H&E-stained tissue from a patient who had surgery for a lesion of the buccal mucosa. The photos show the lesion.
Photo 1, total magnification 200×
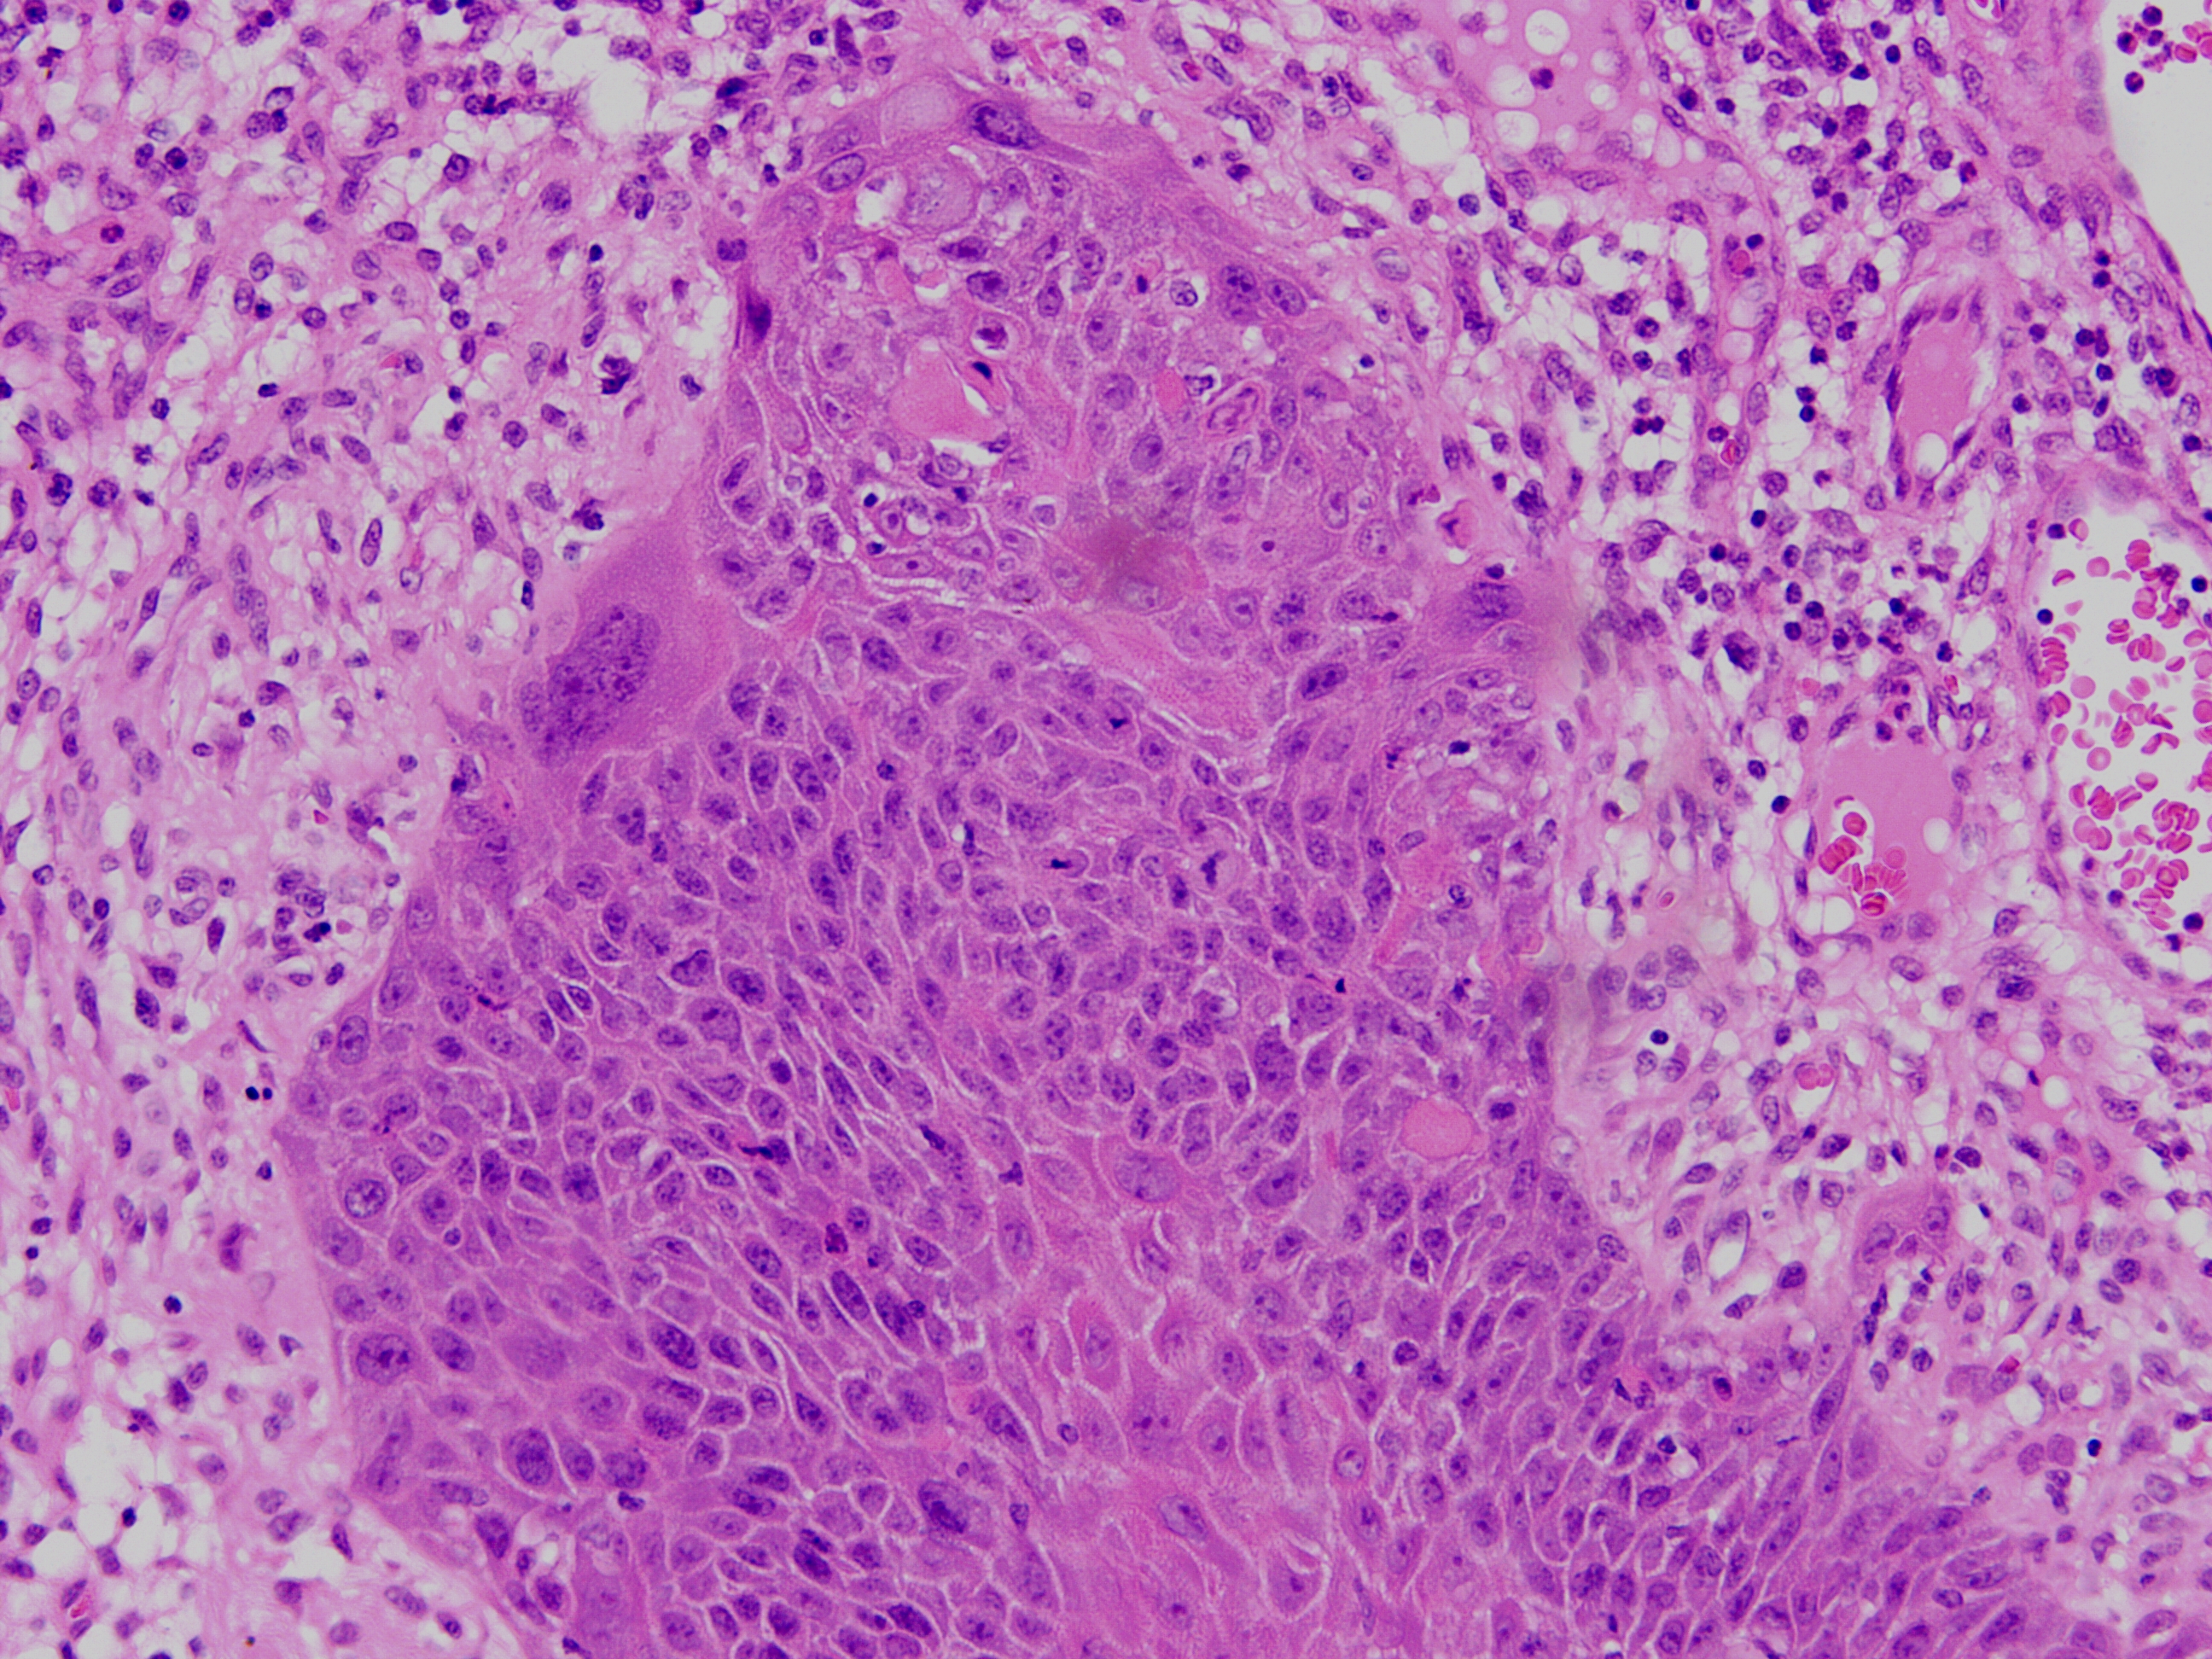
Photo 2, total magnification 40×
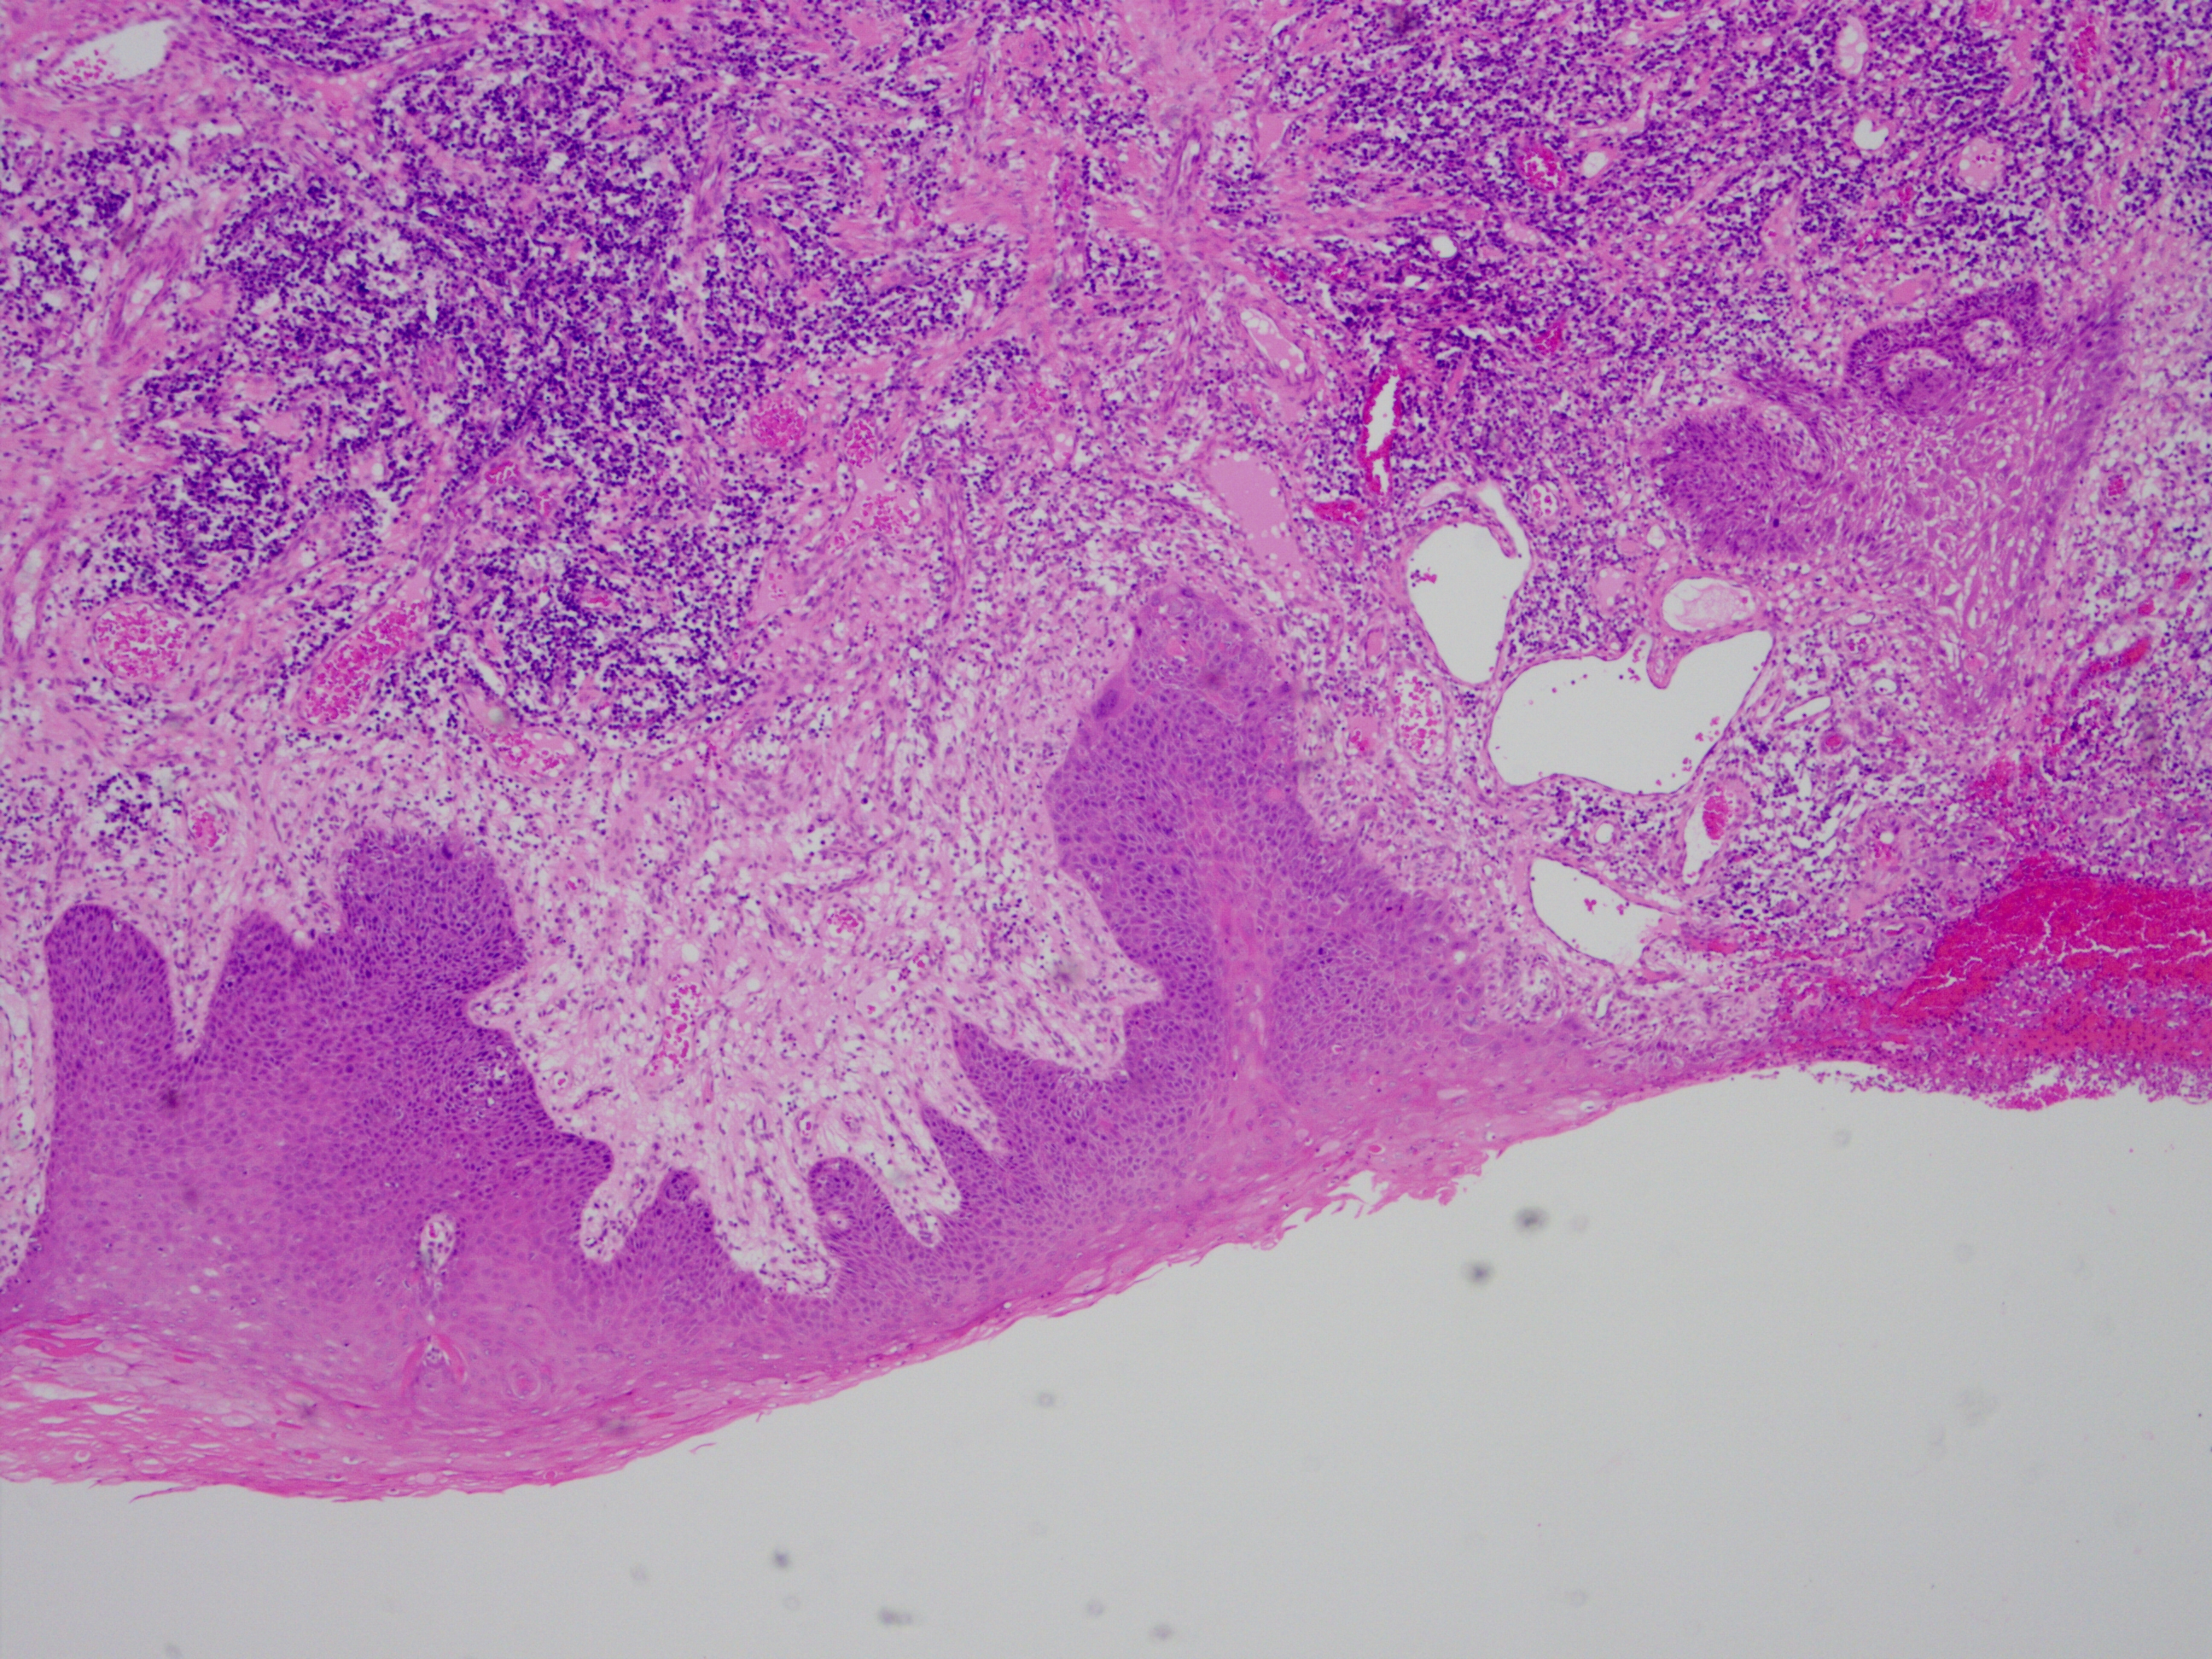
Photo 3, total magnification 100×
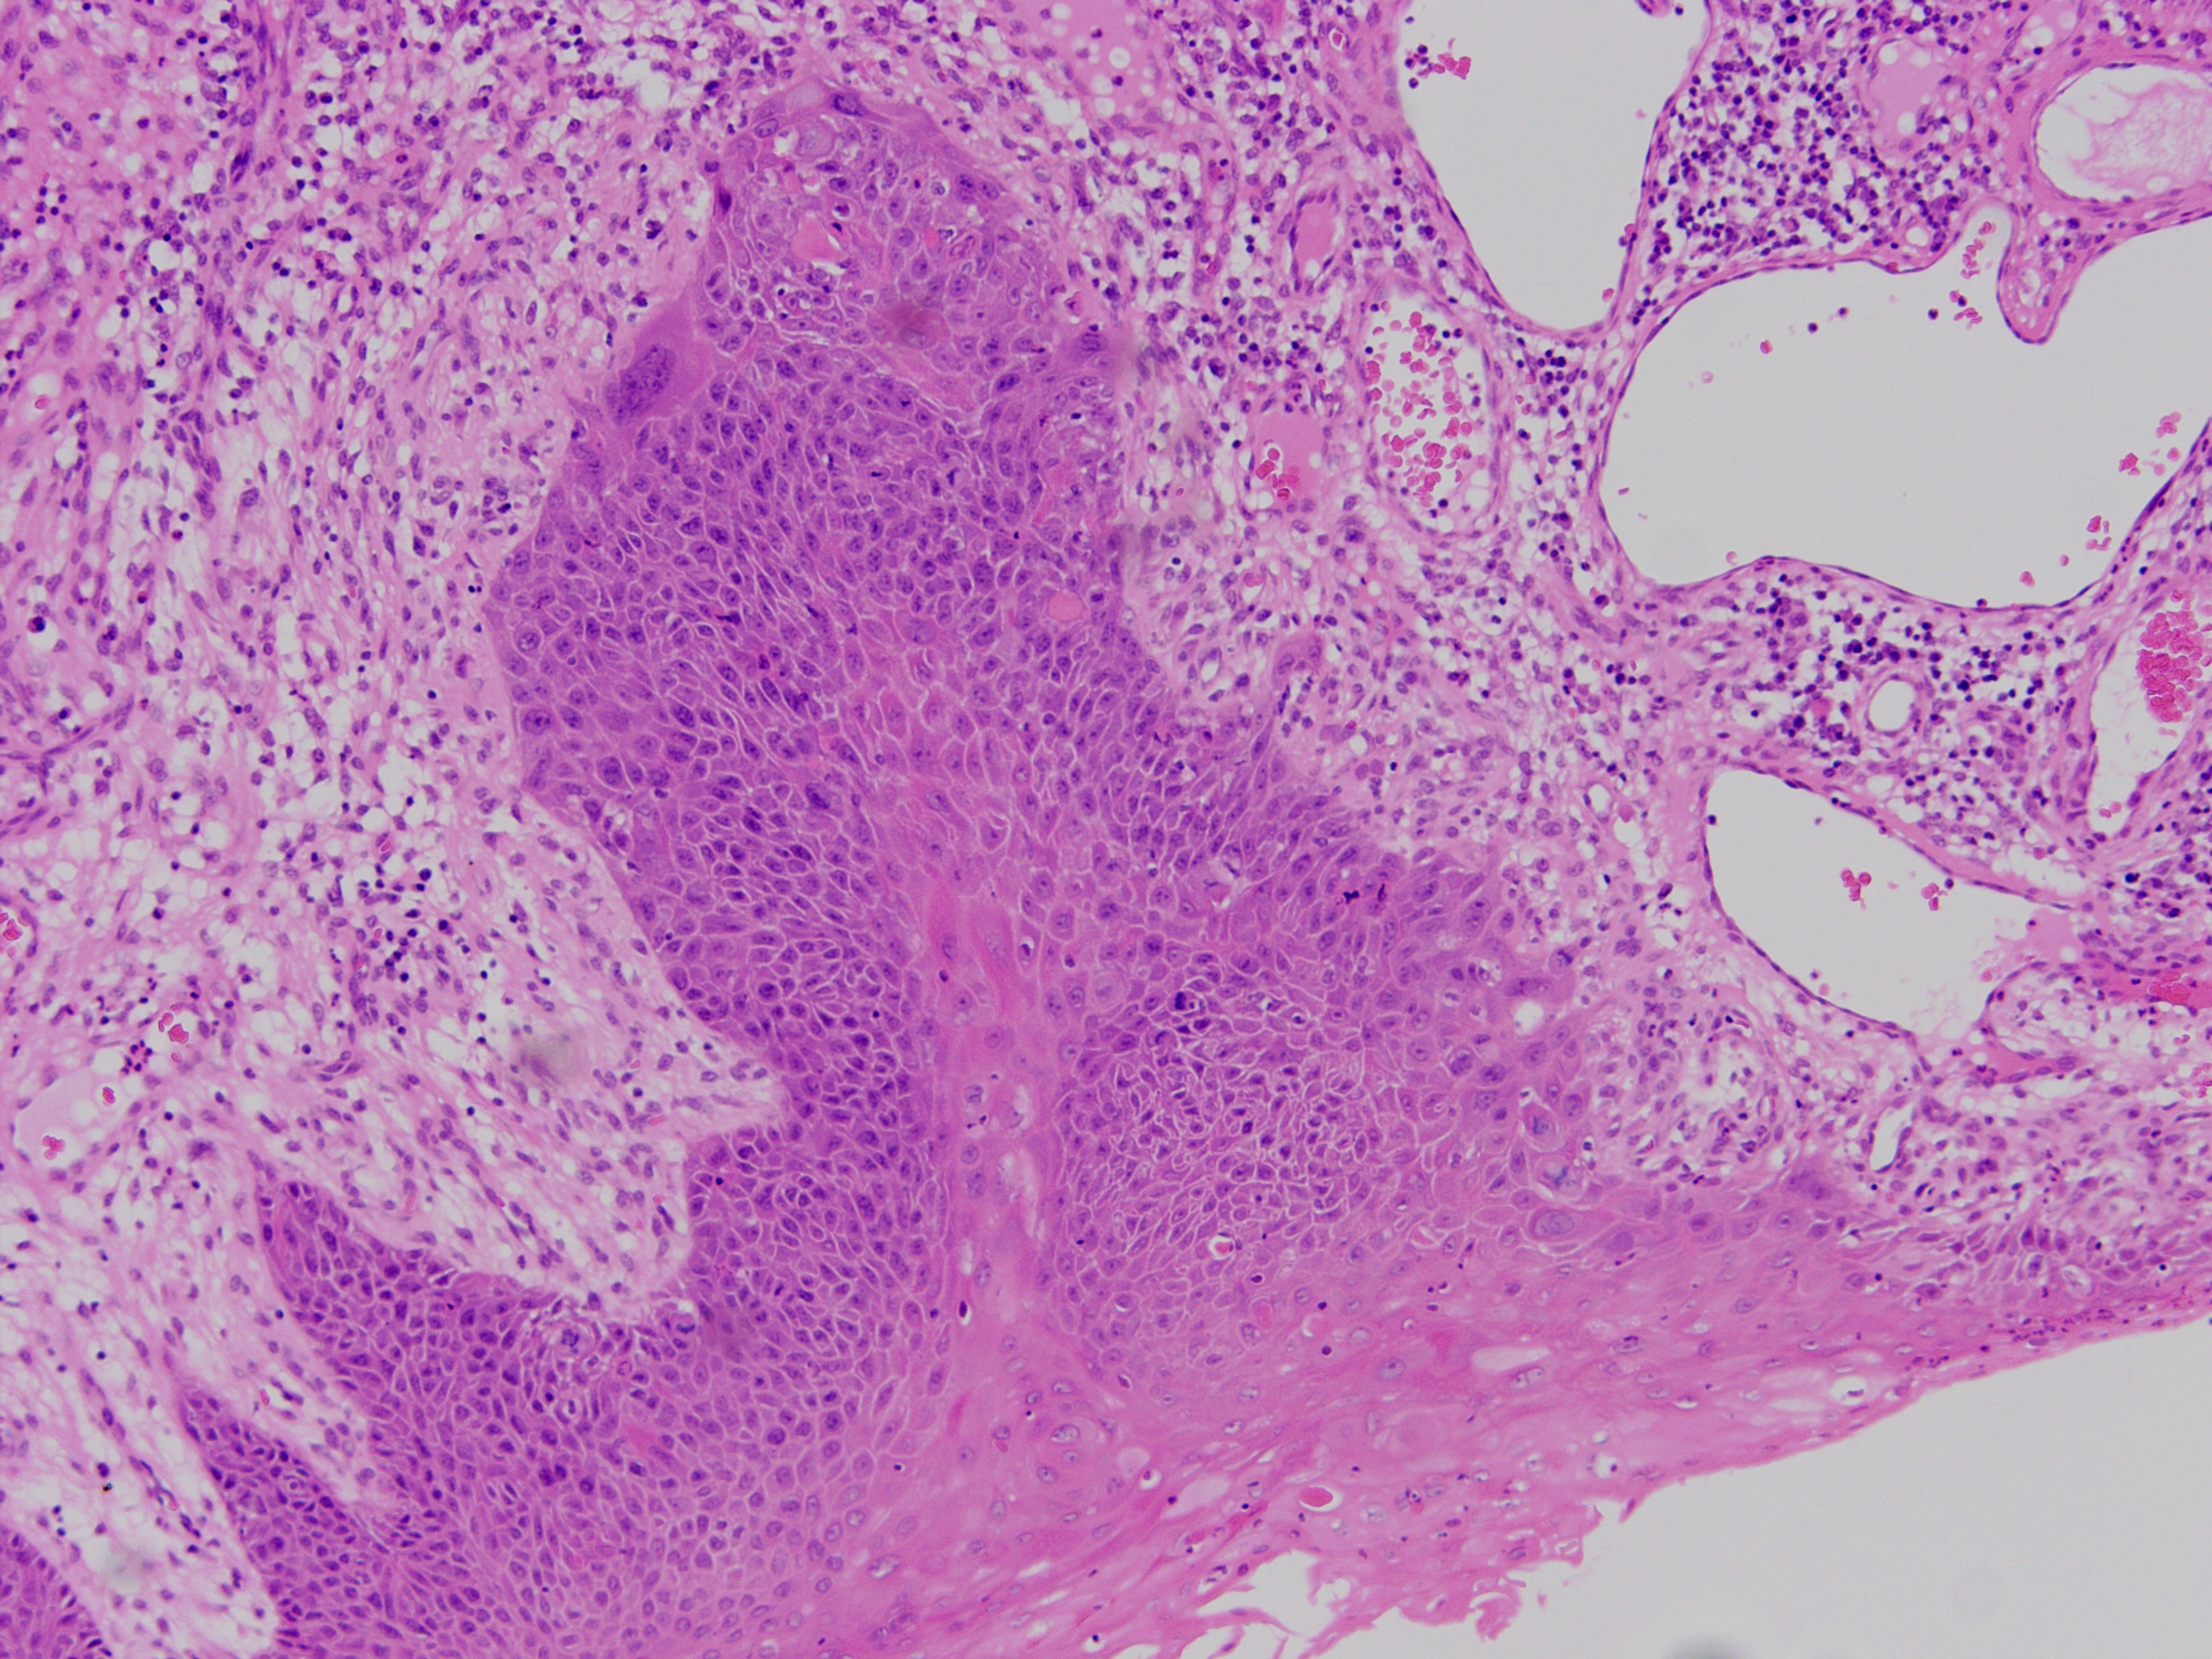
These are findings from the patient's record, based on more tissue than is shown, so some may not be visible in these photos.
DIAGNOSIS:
Oral squamous cell carcinoma, well differentiated.
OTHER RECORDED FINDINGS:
The record shows no vascular invasion, perineural invasion or regional lymph node metastasis. The resection margin was clear of tumor.